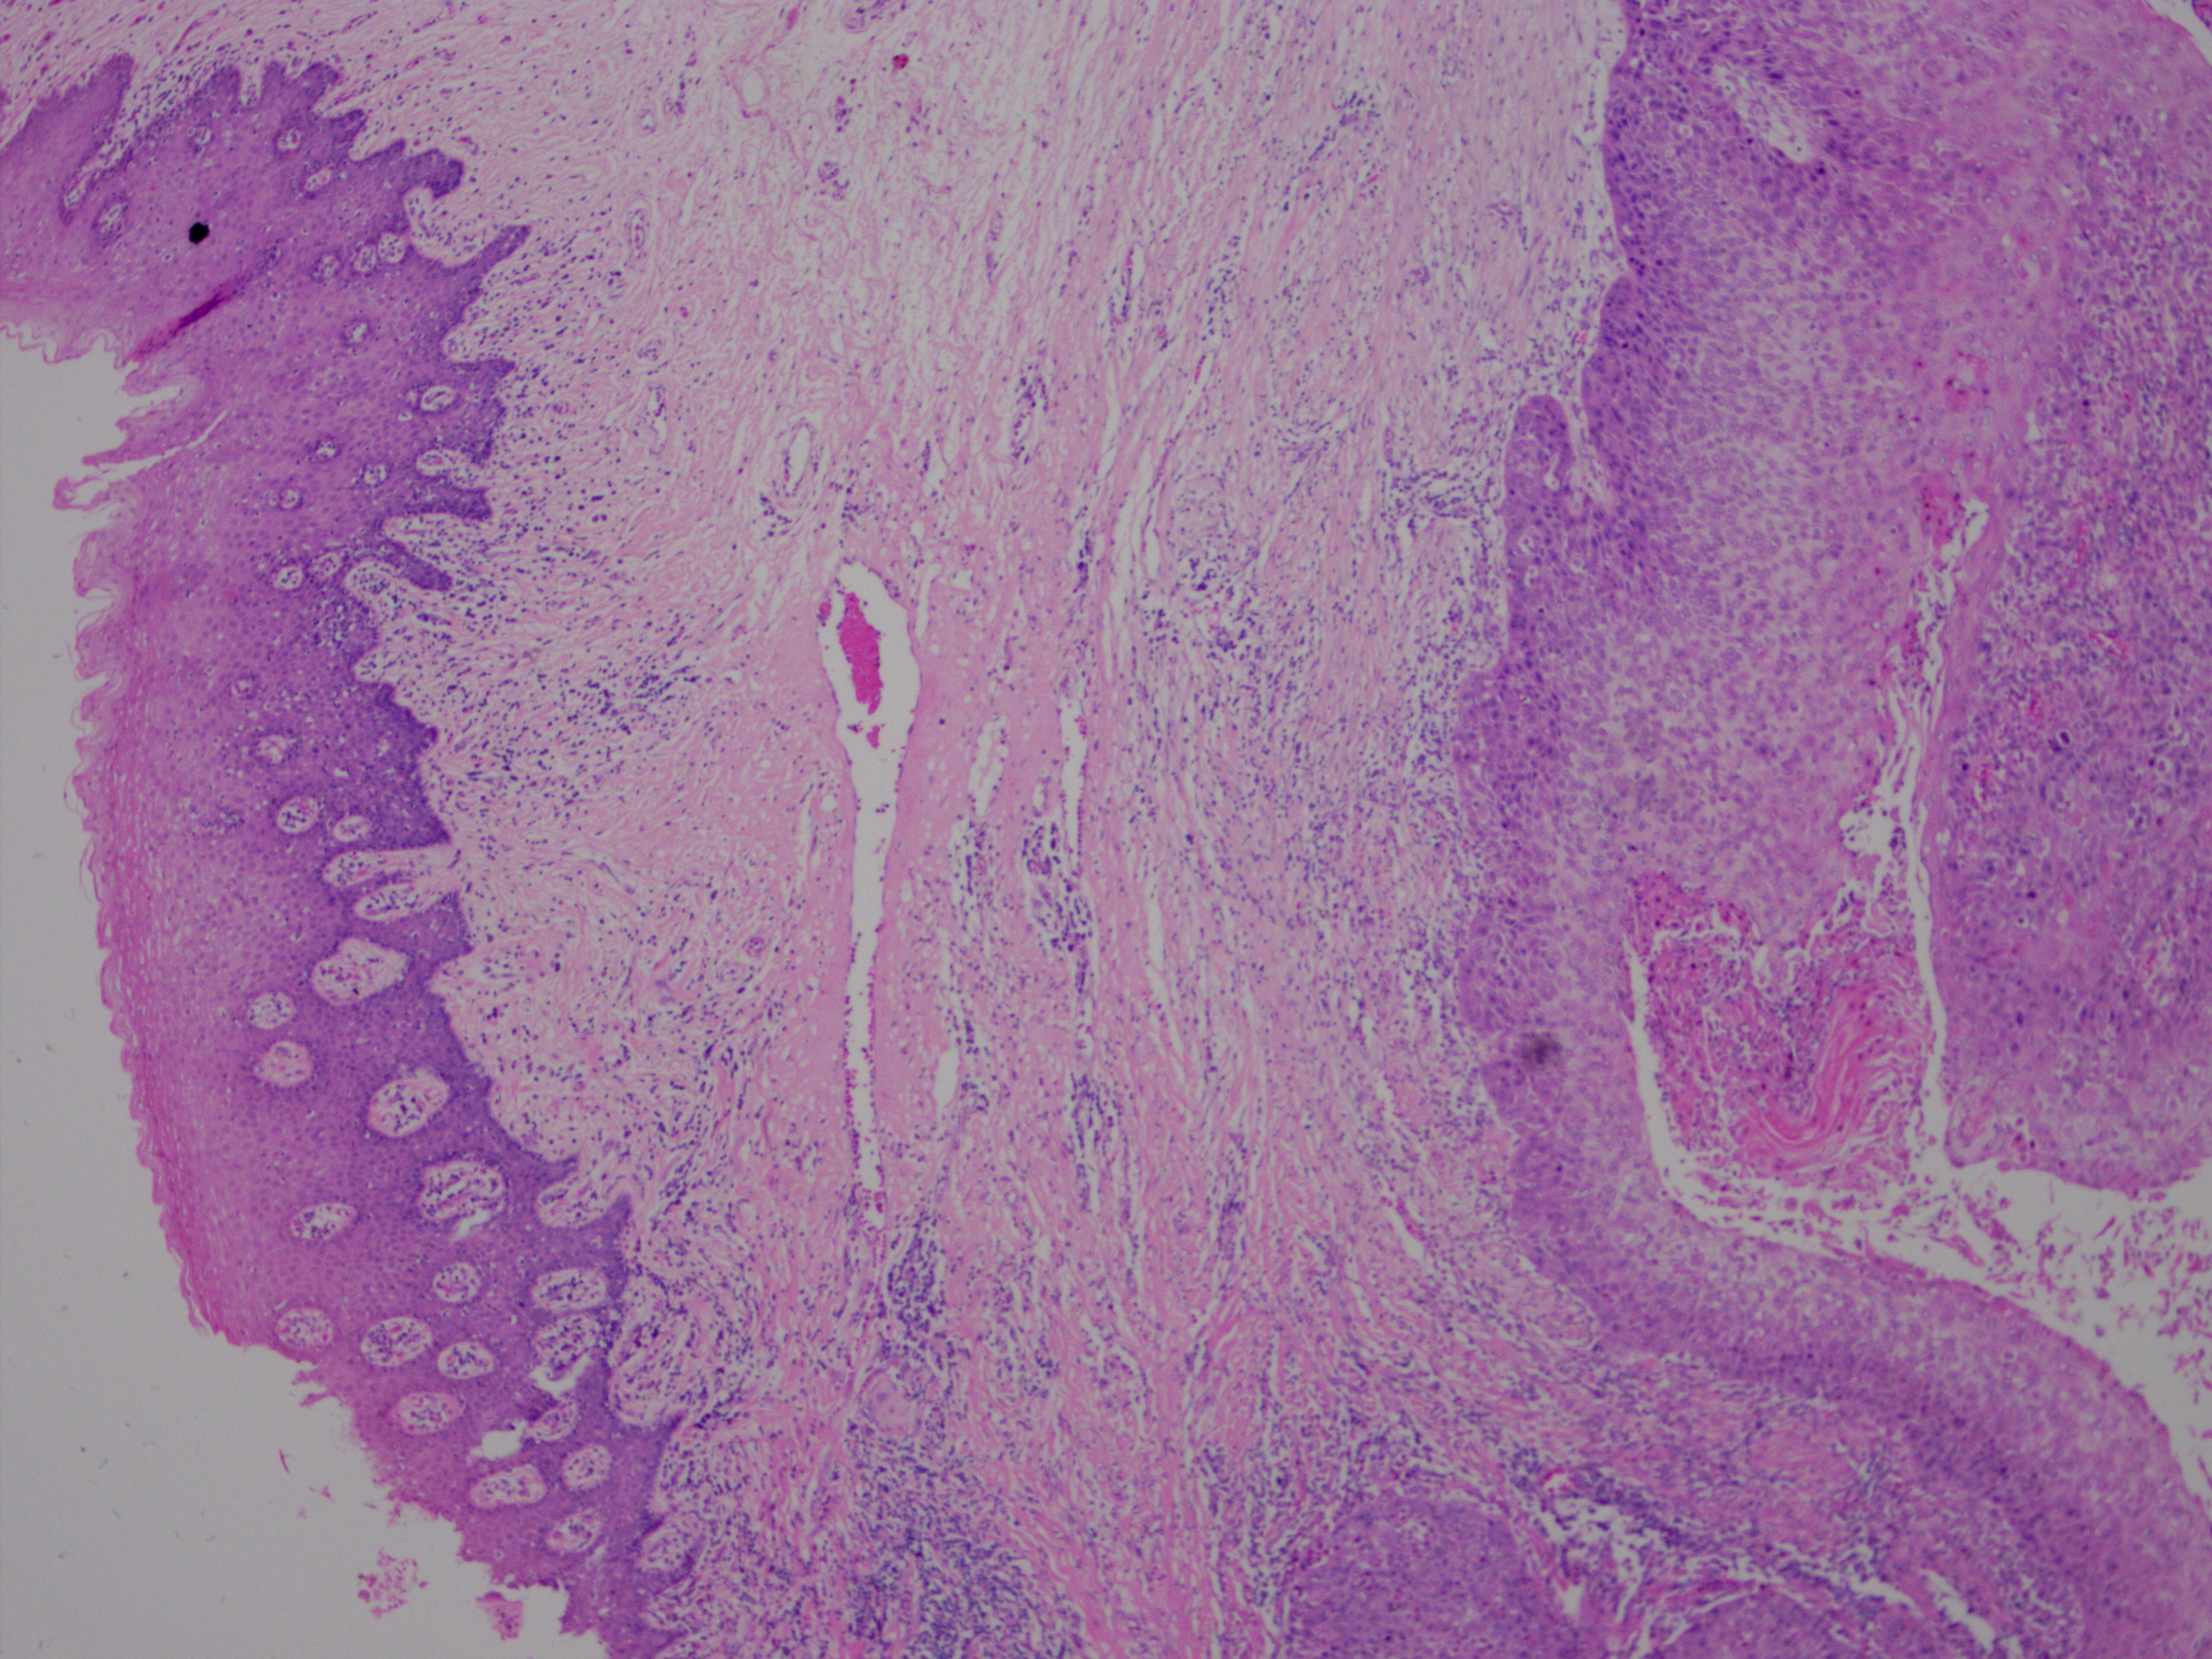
(H&E, 4x objective)
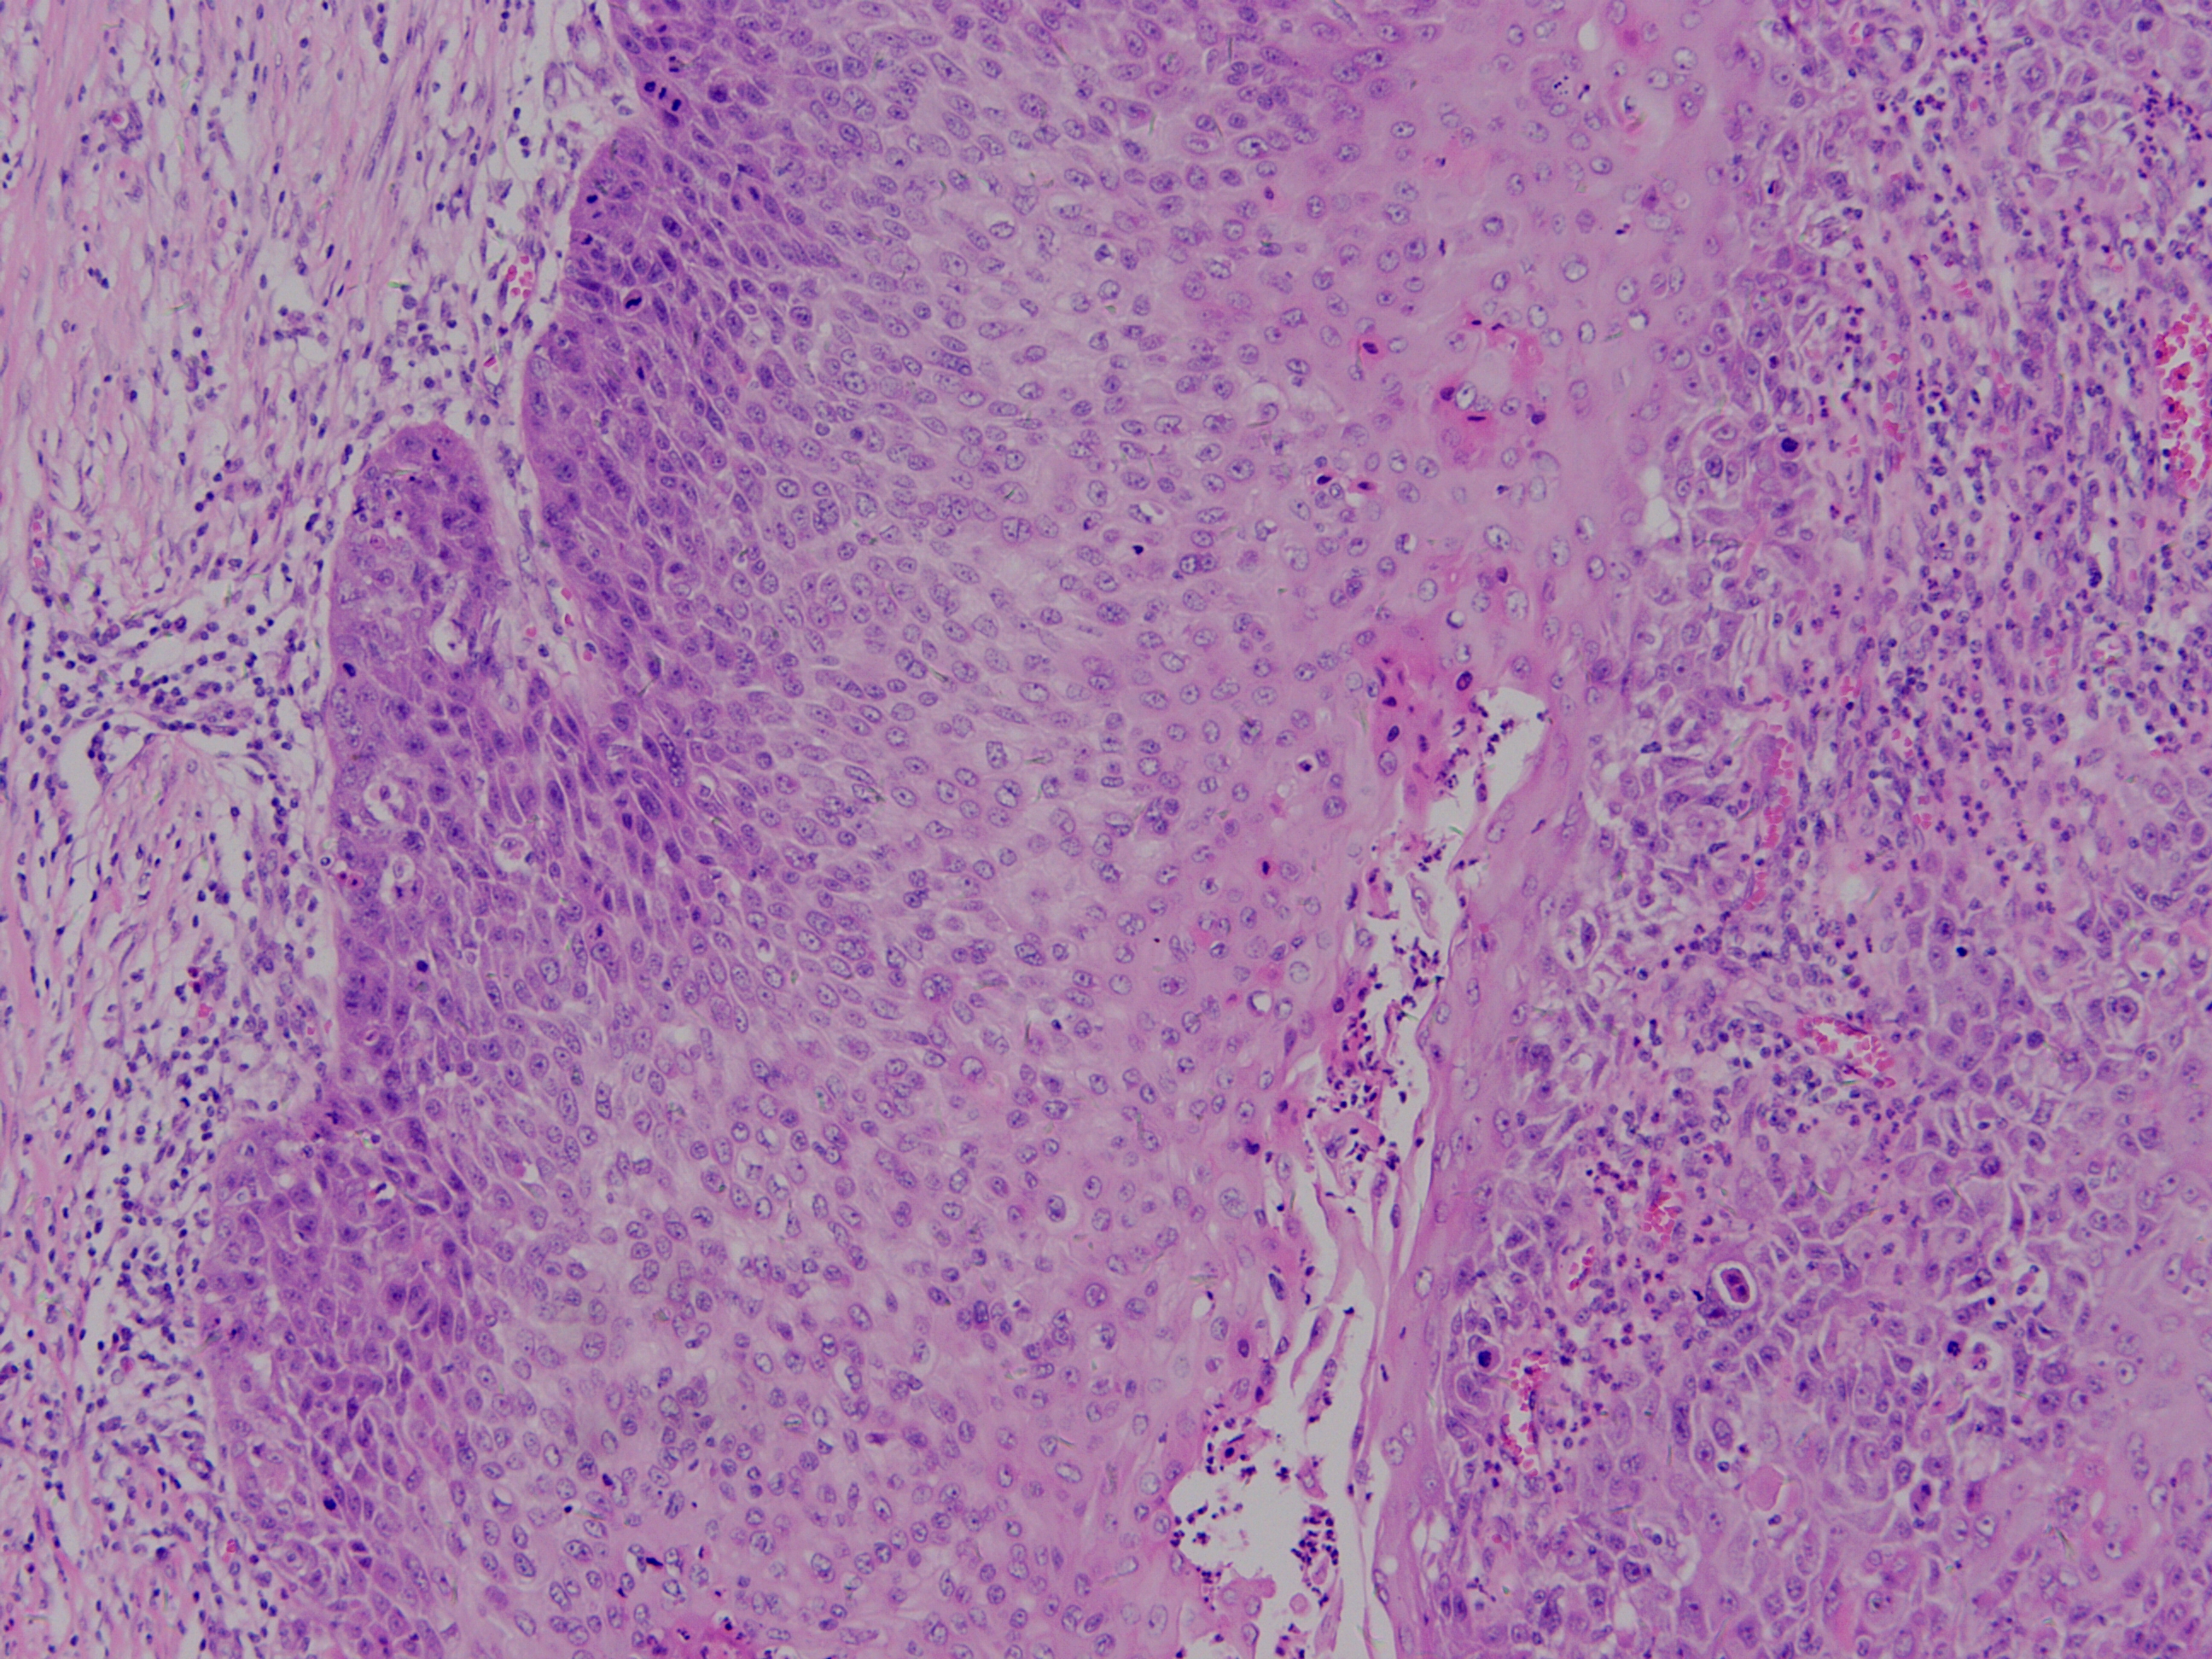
(H&E, 10x objective)
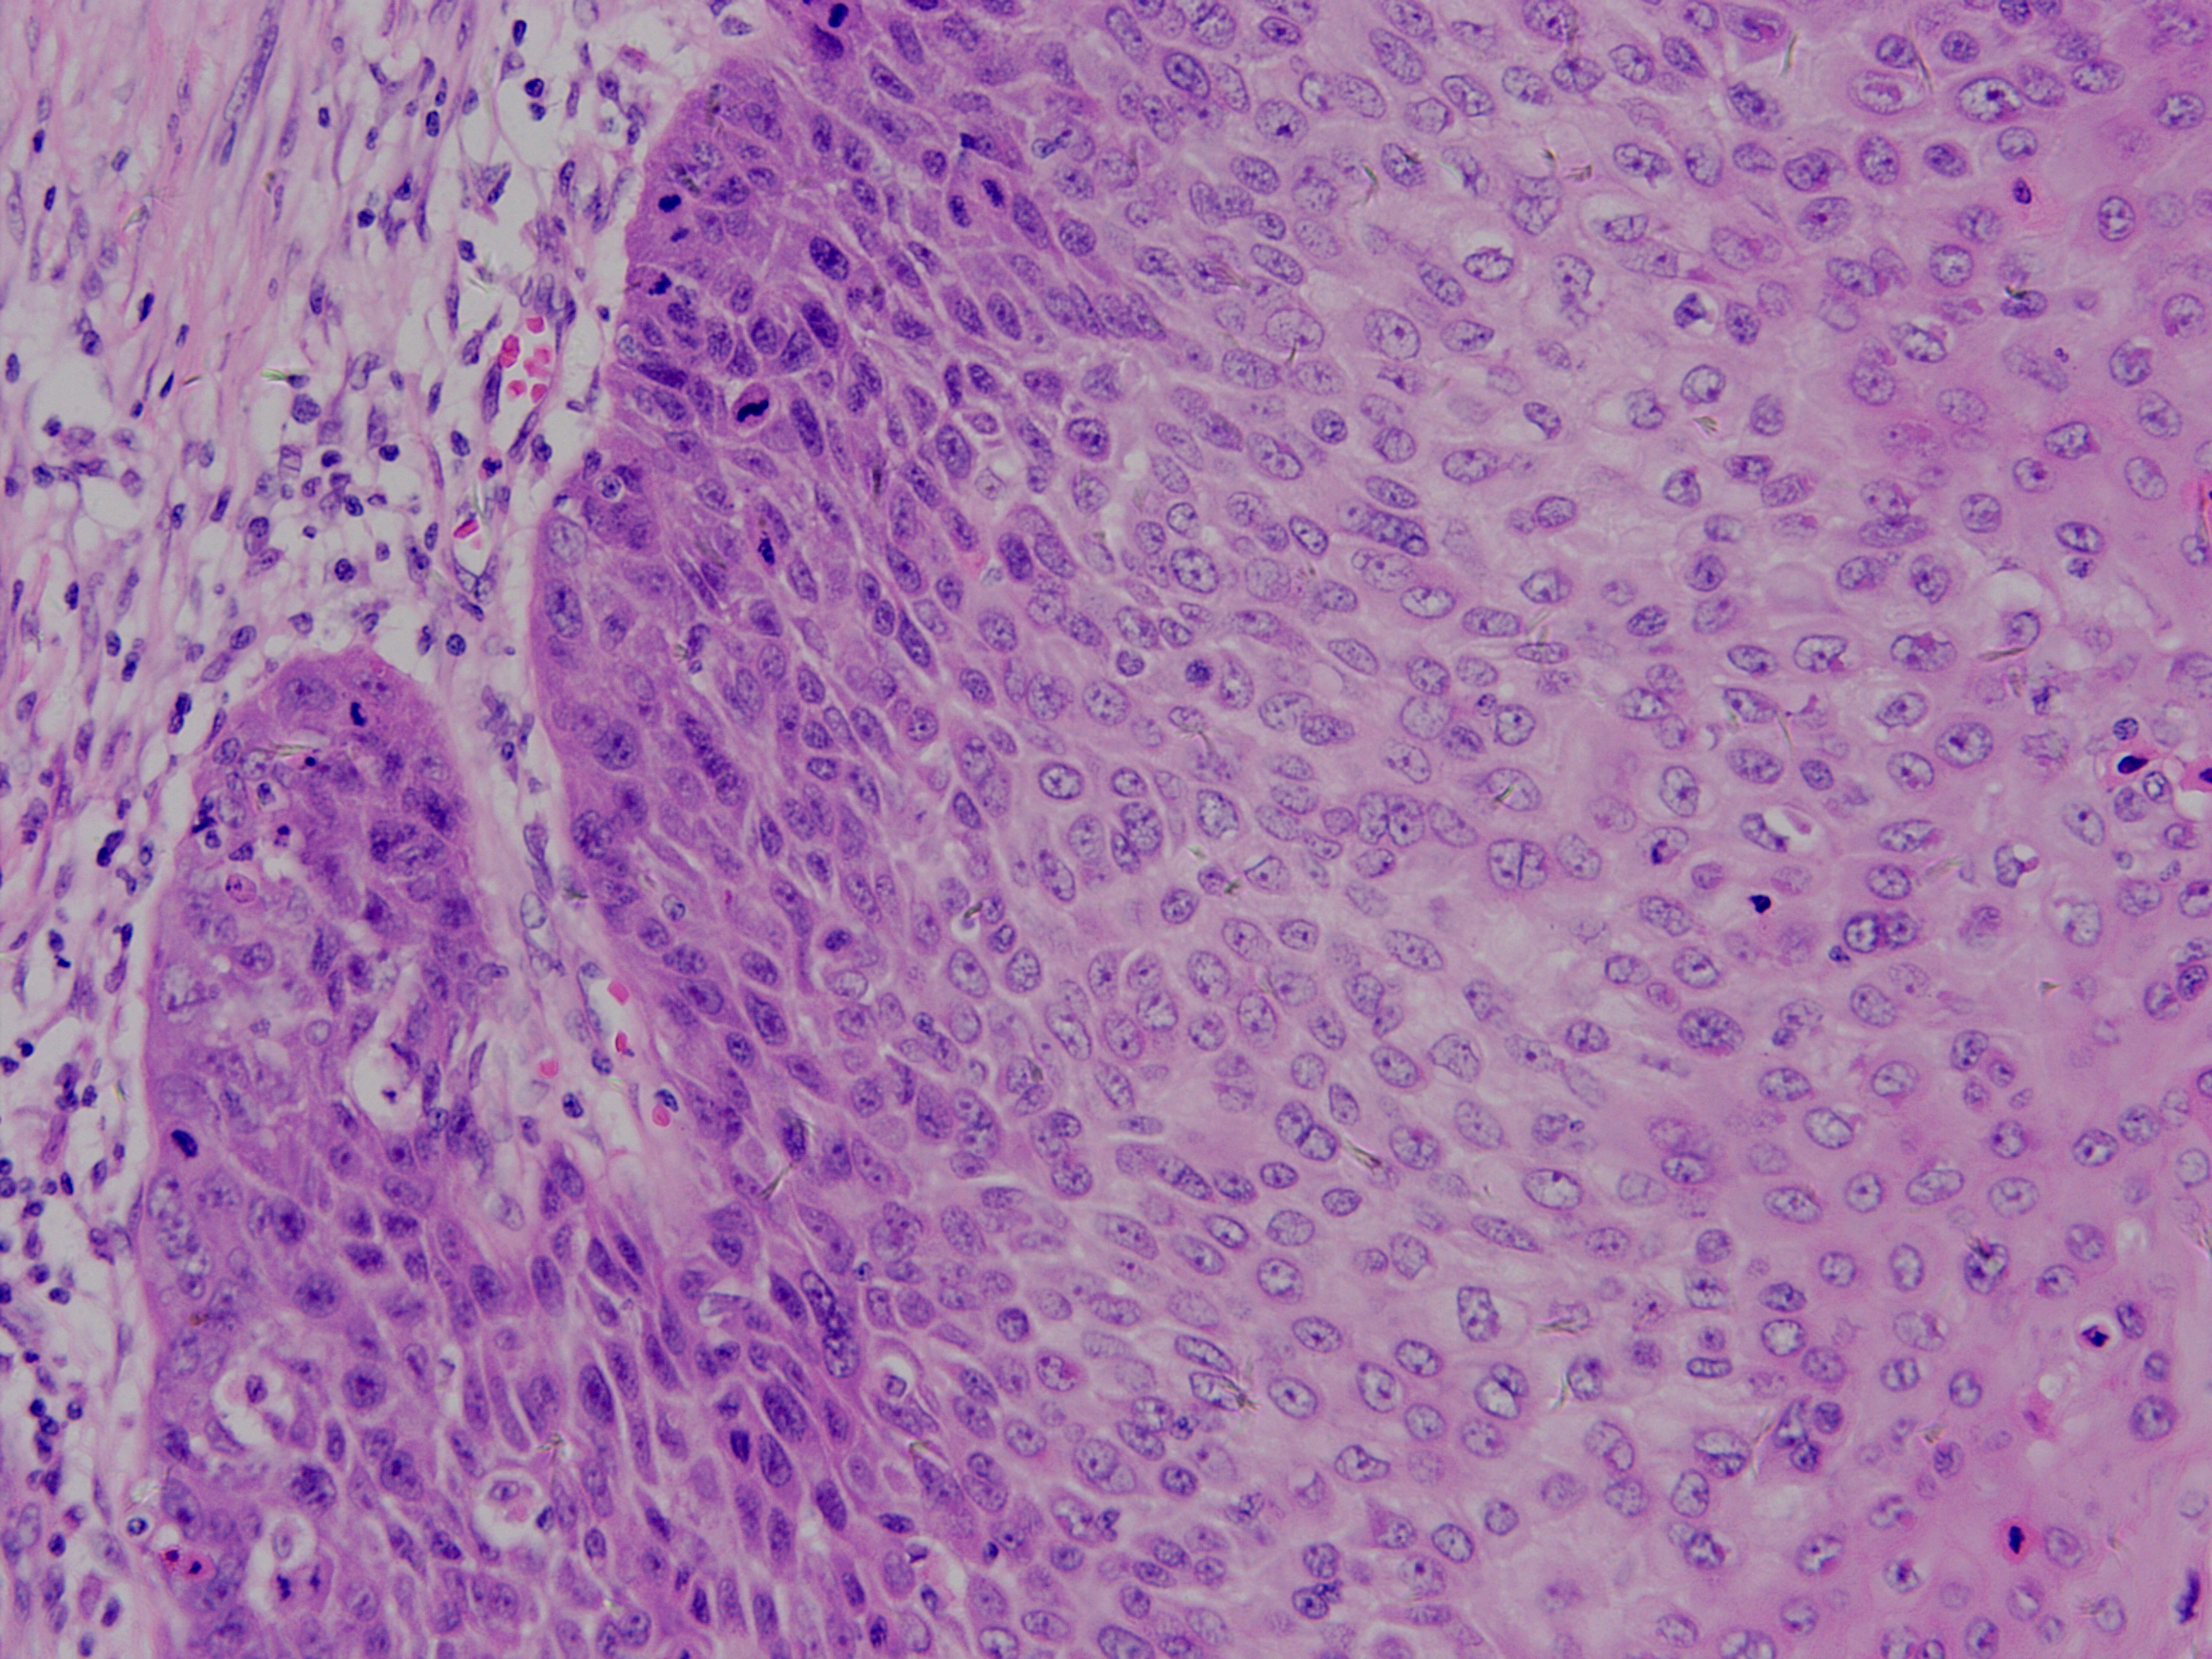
(H&E, 20x objective)
Hematoxylin and eosin section from the gingiva or jaw, with the tumor photographed through the microscope.
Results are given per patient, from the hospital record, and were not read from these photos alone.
Diagnosis: oral squamous cell carcinoma
Differentiation: well differentiated
Vascular invasion: none recorded
Perineural invasion: none recorded
Regional lymph node metastasis: none recorded
Resection margin: clear of tumor